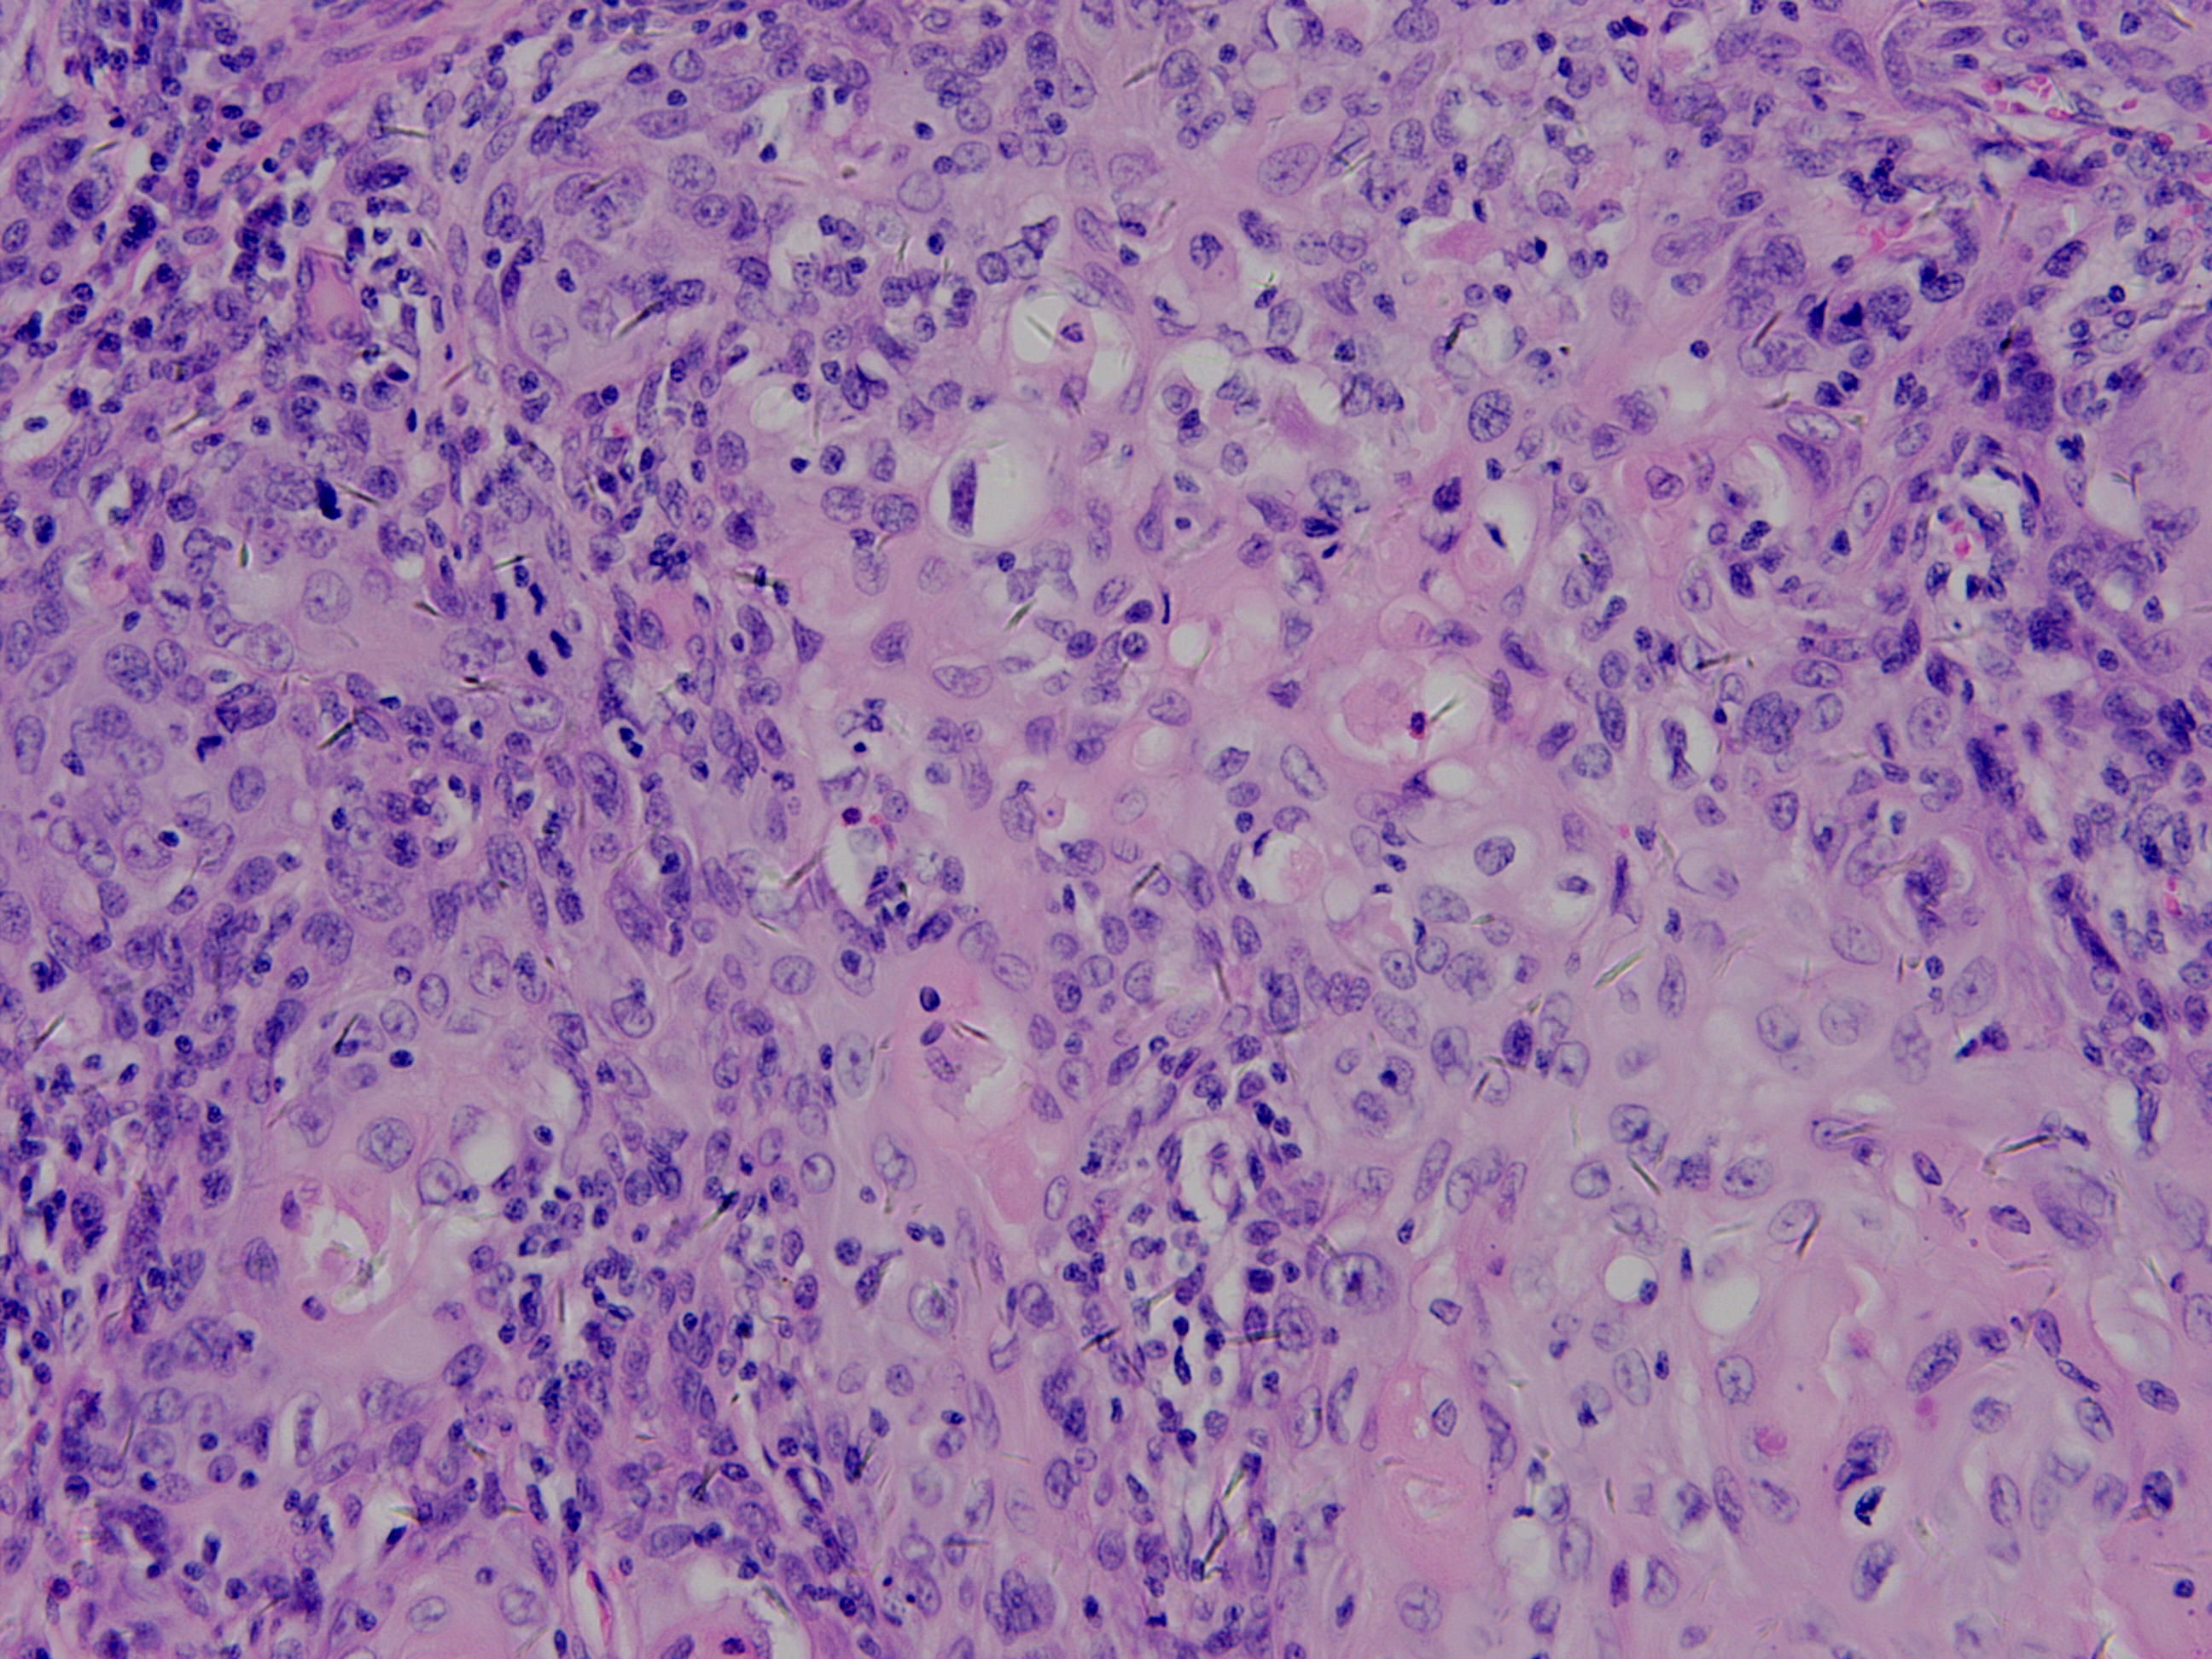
View 1: original magnification x200.
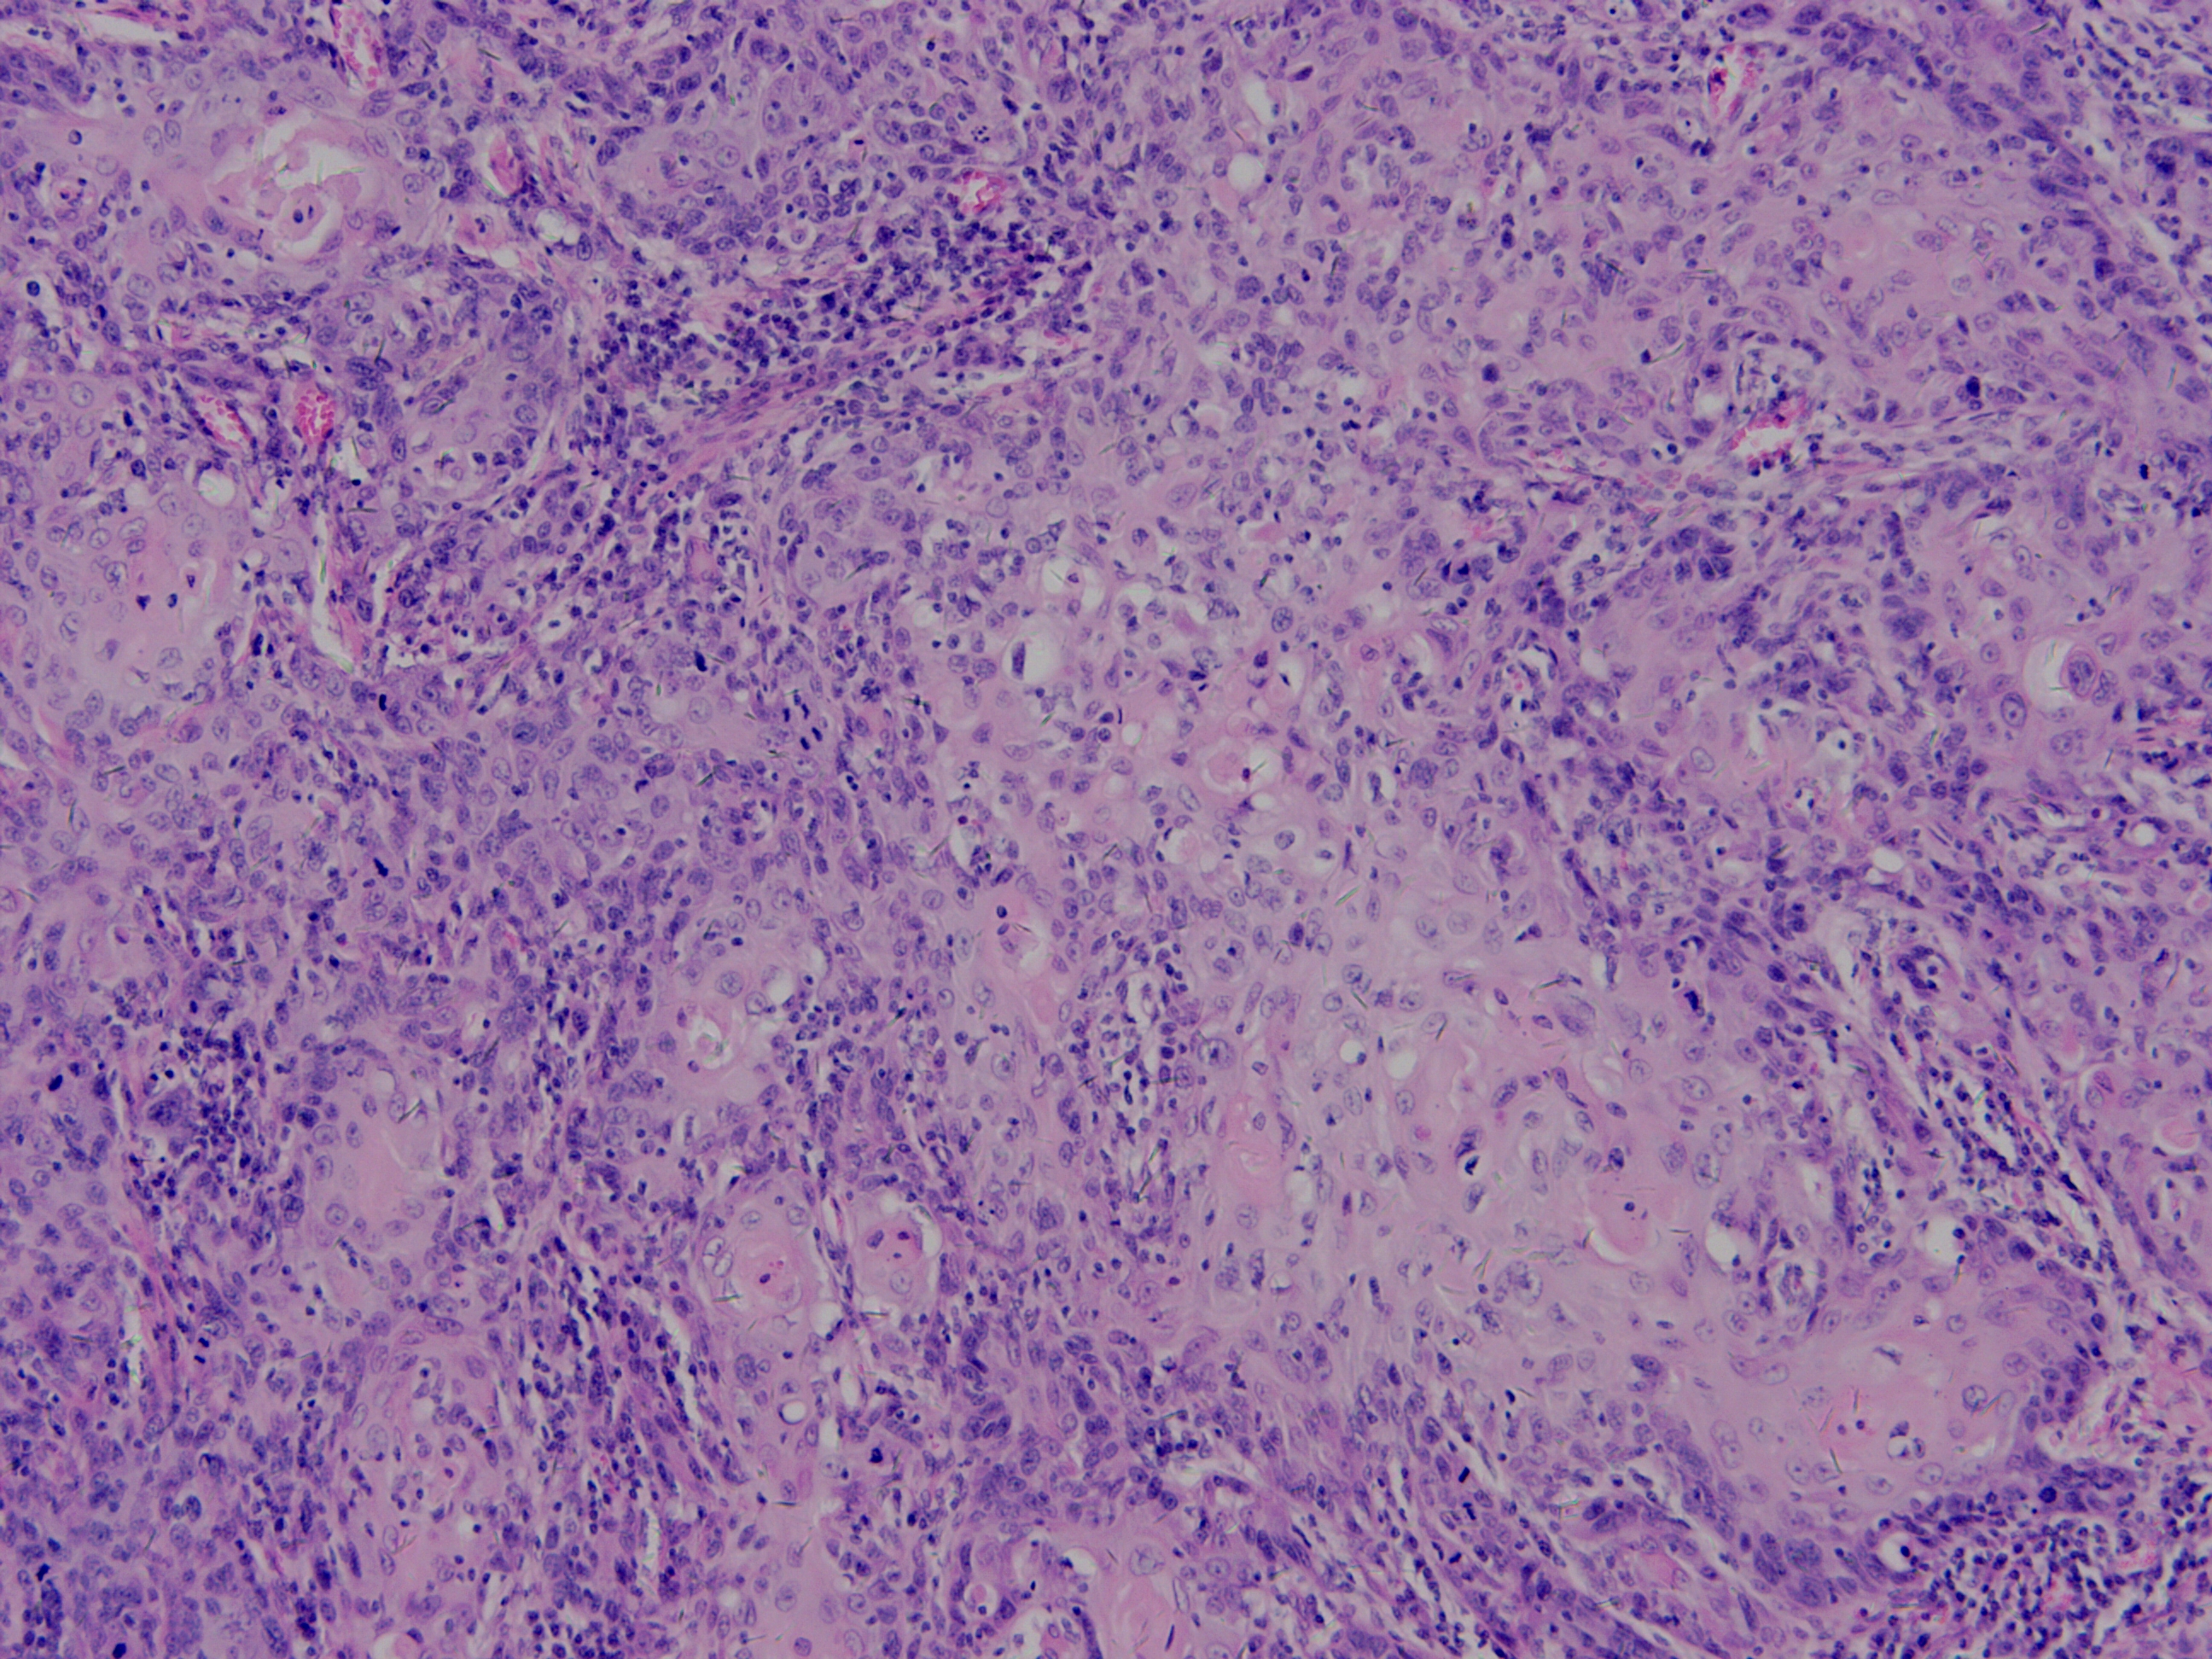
View 2: original magnification x100.
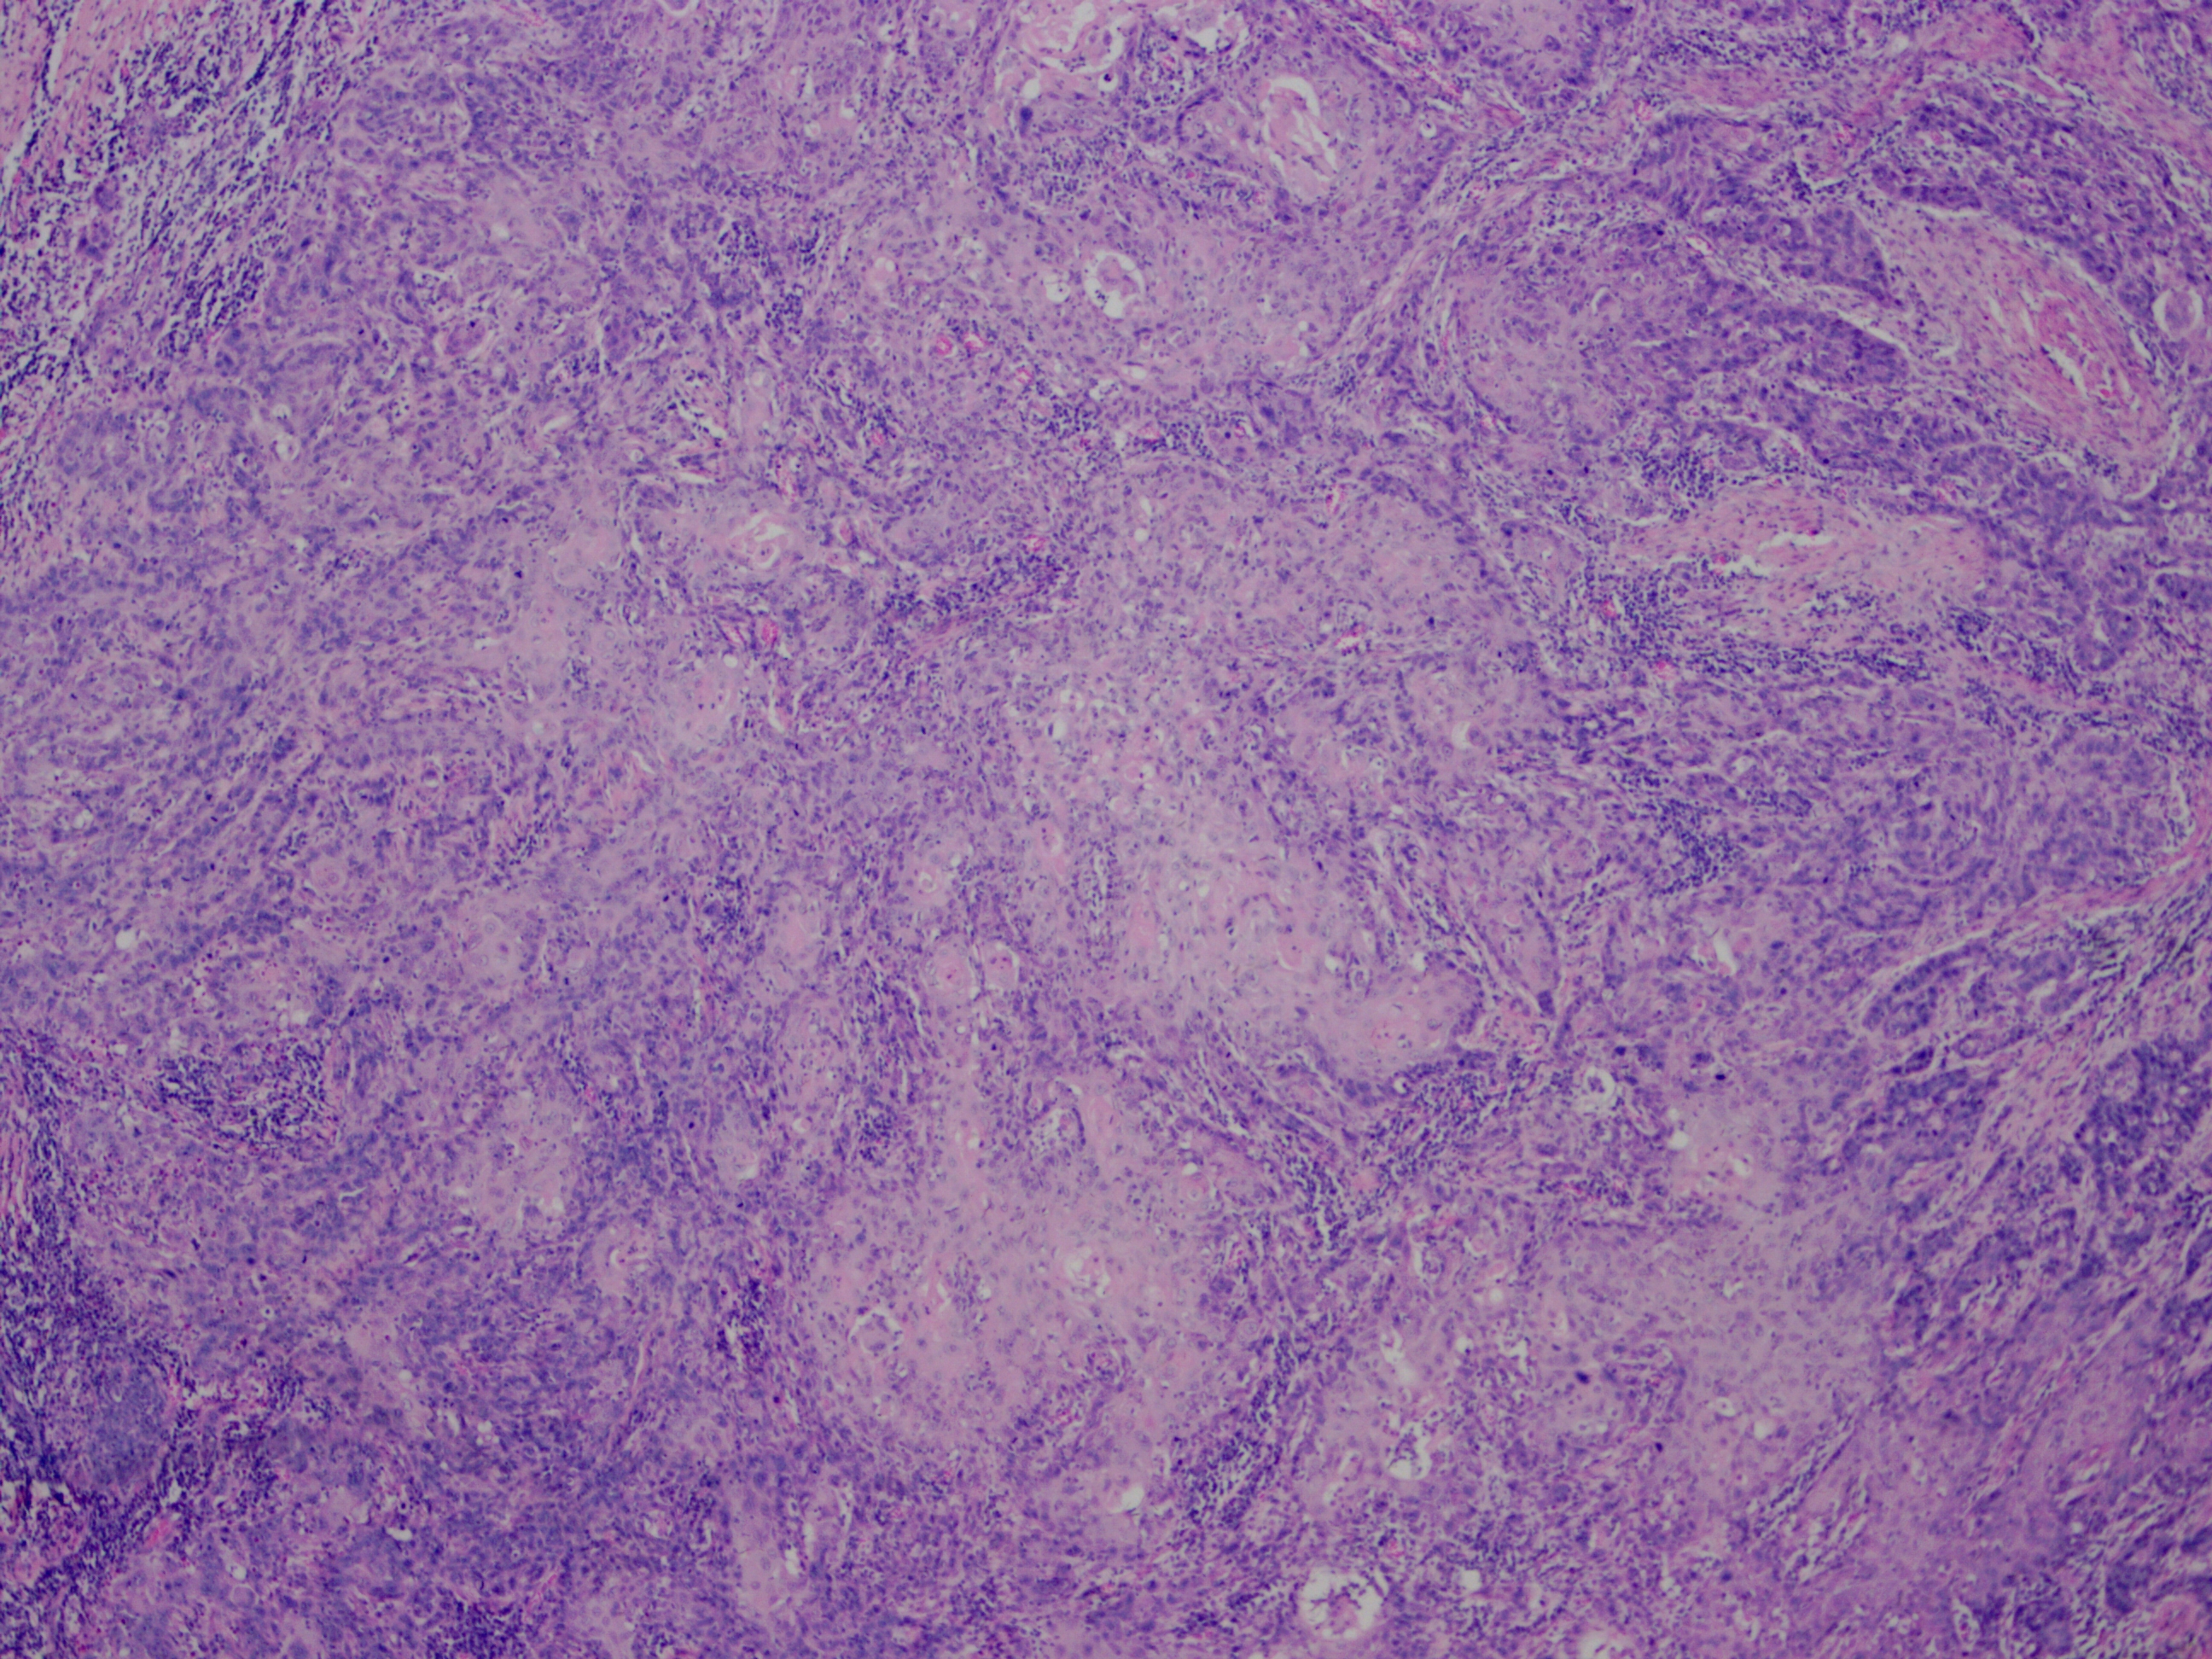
View 3: original magnification x40.
Hematoxylin and eosin section from the gingiva or jaw, with the center of the lesion photographed through the microscope.
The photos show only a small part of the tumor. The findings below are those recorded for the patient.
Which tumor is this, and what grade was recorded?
Moderately differentiated oral squamous cell carcinoma.
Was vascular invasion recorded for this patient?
No.
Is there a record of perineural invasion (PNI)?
No.
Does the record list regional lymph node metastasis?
Yes.
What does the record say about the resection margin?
Negative.